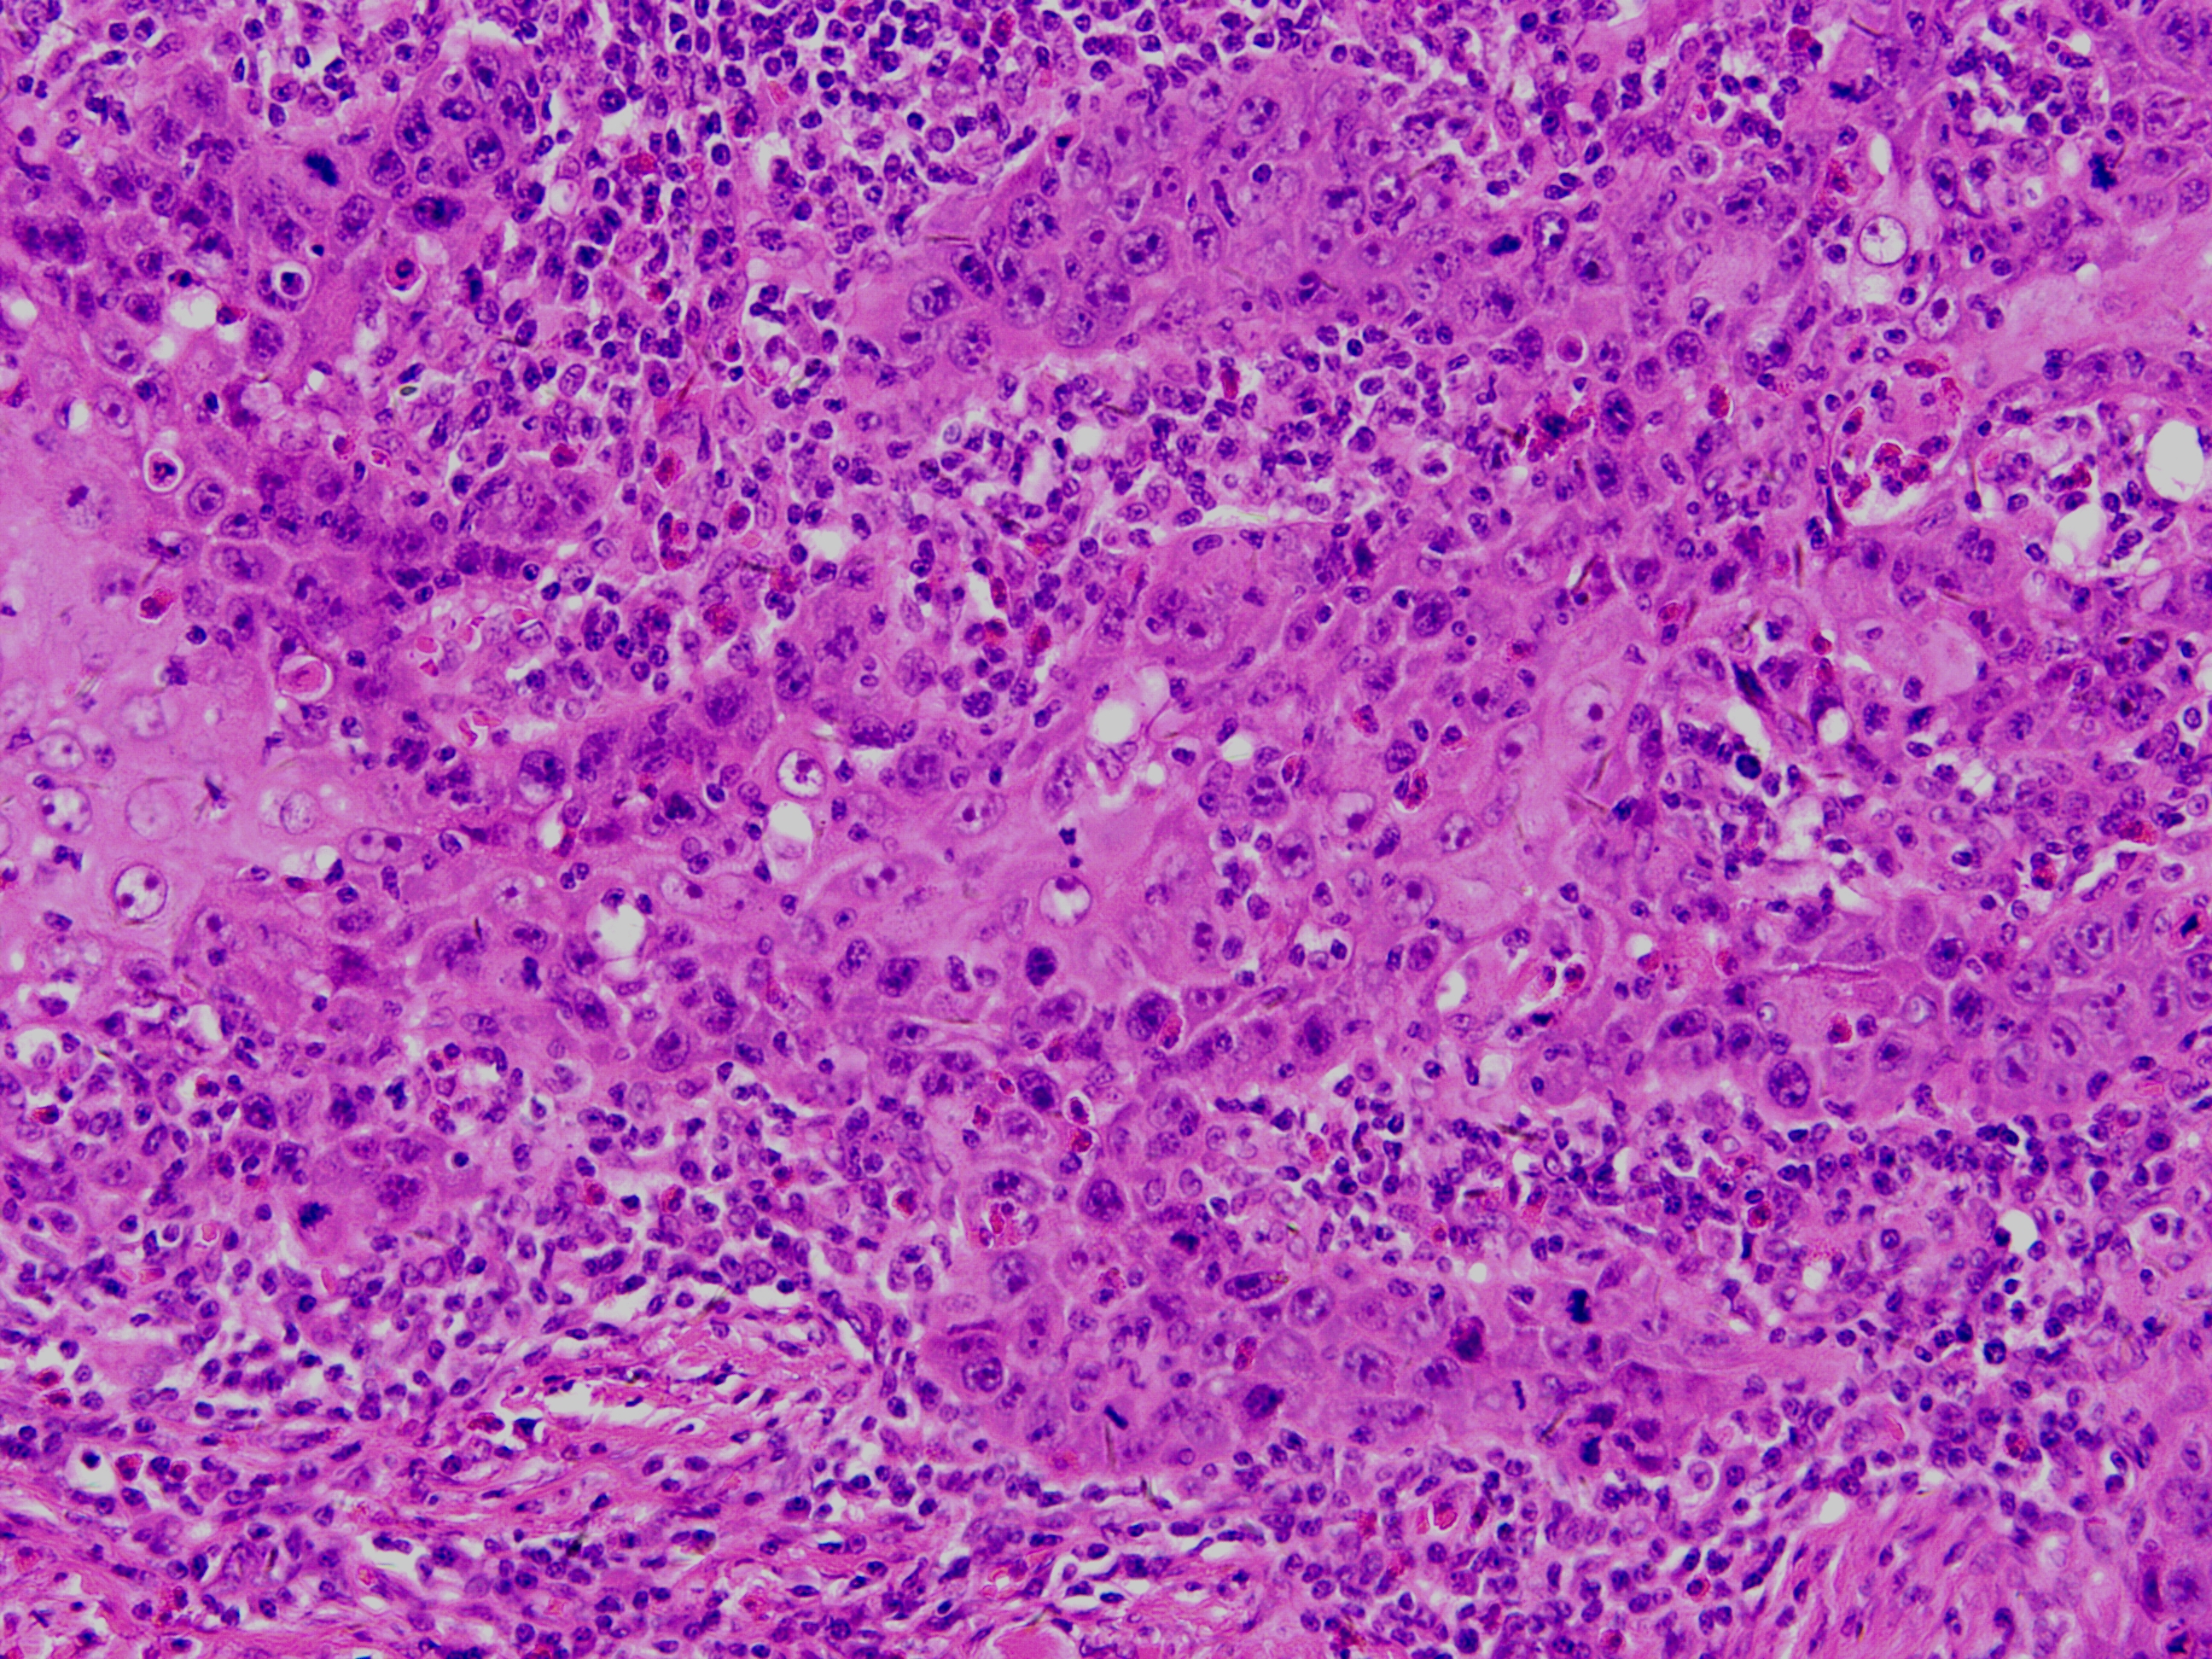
Figure 1. H&E, original magnification ×200.
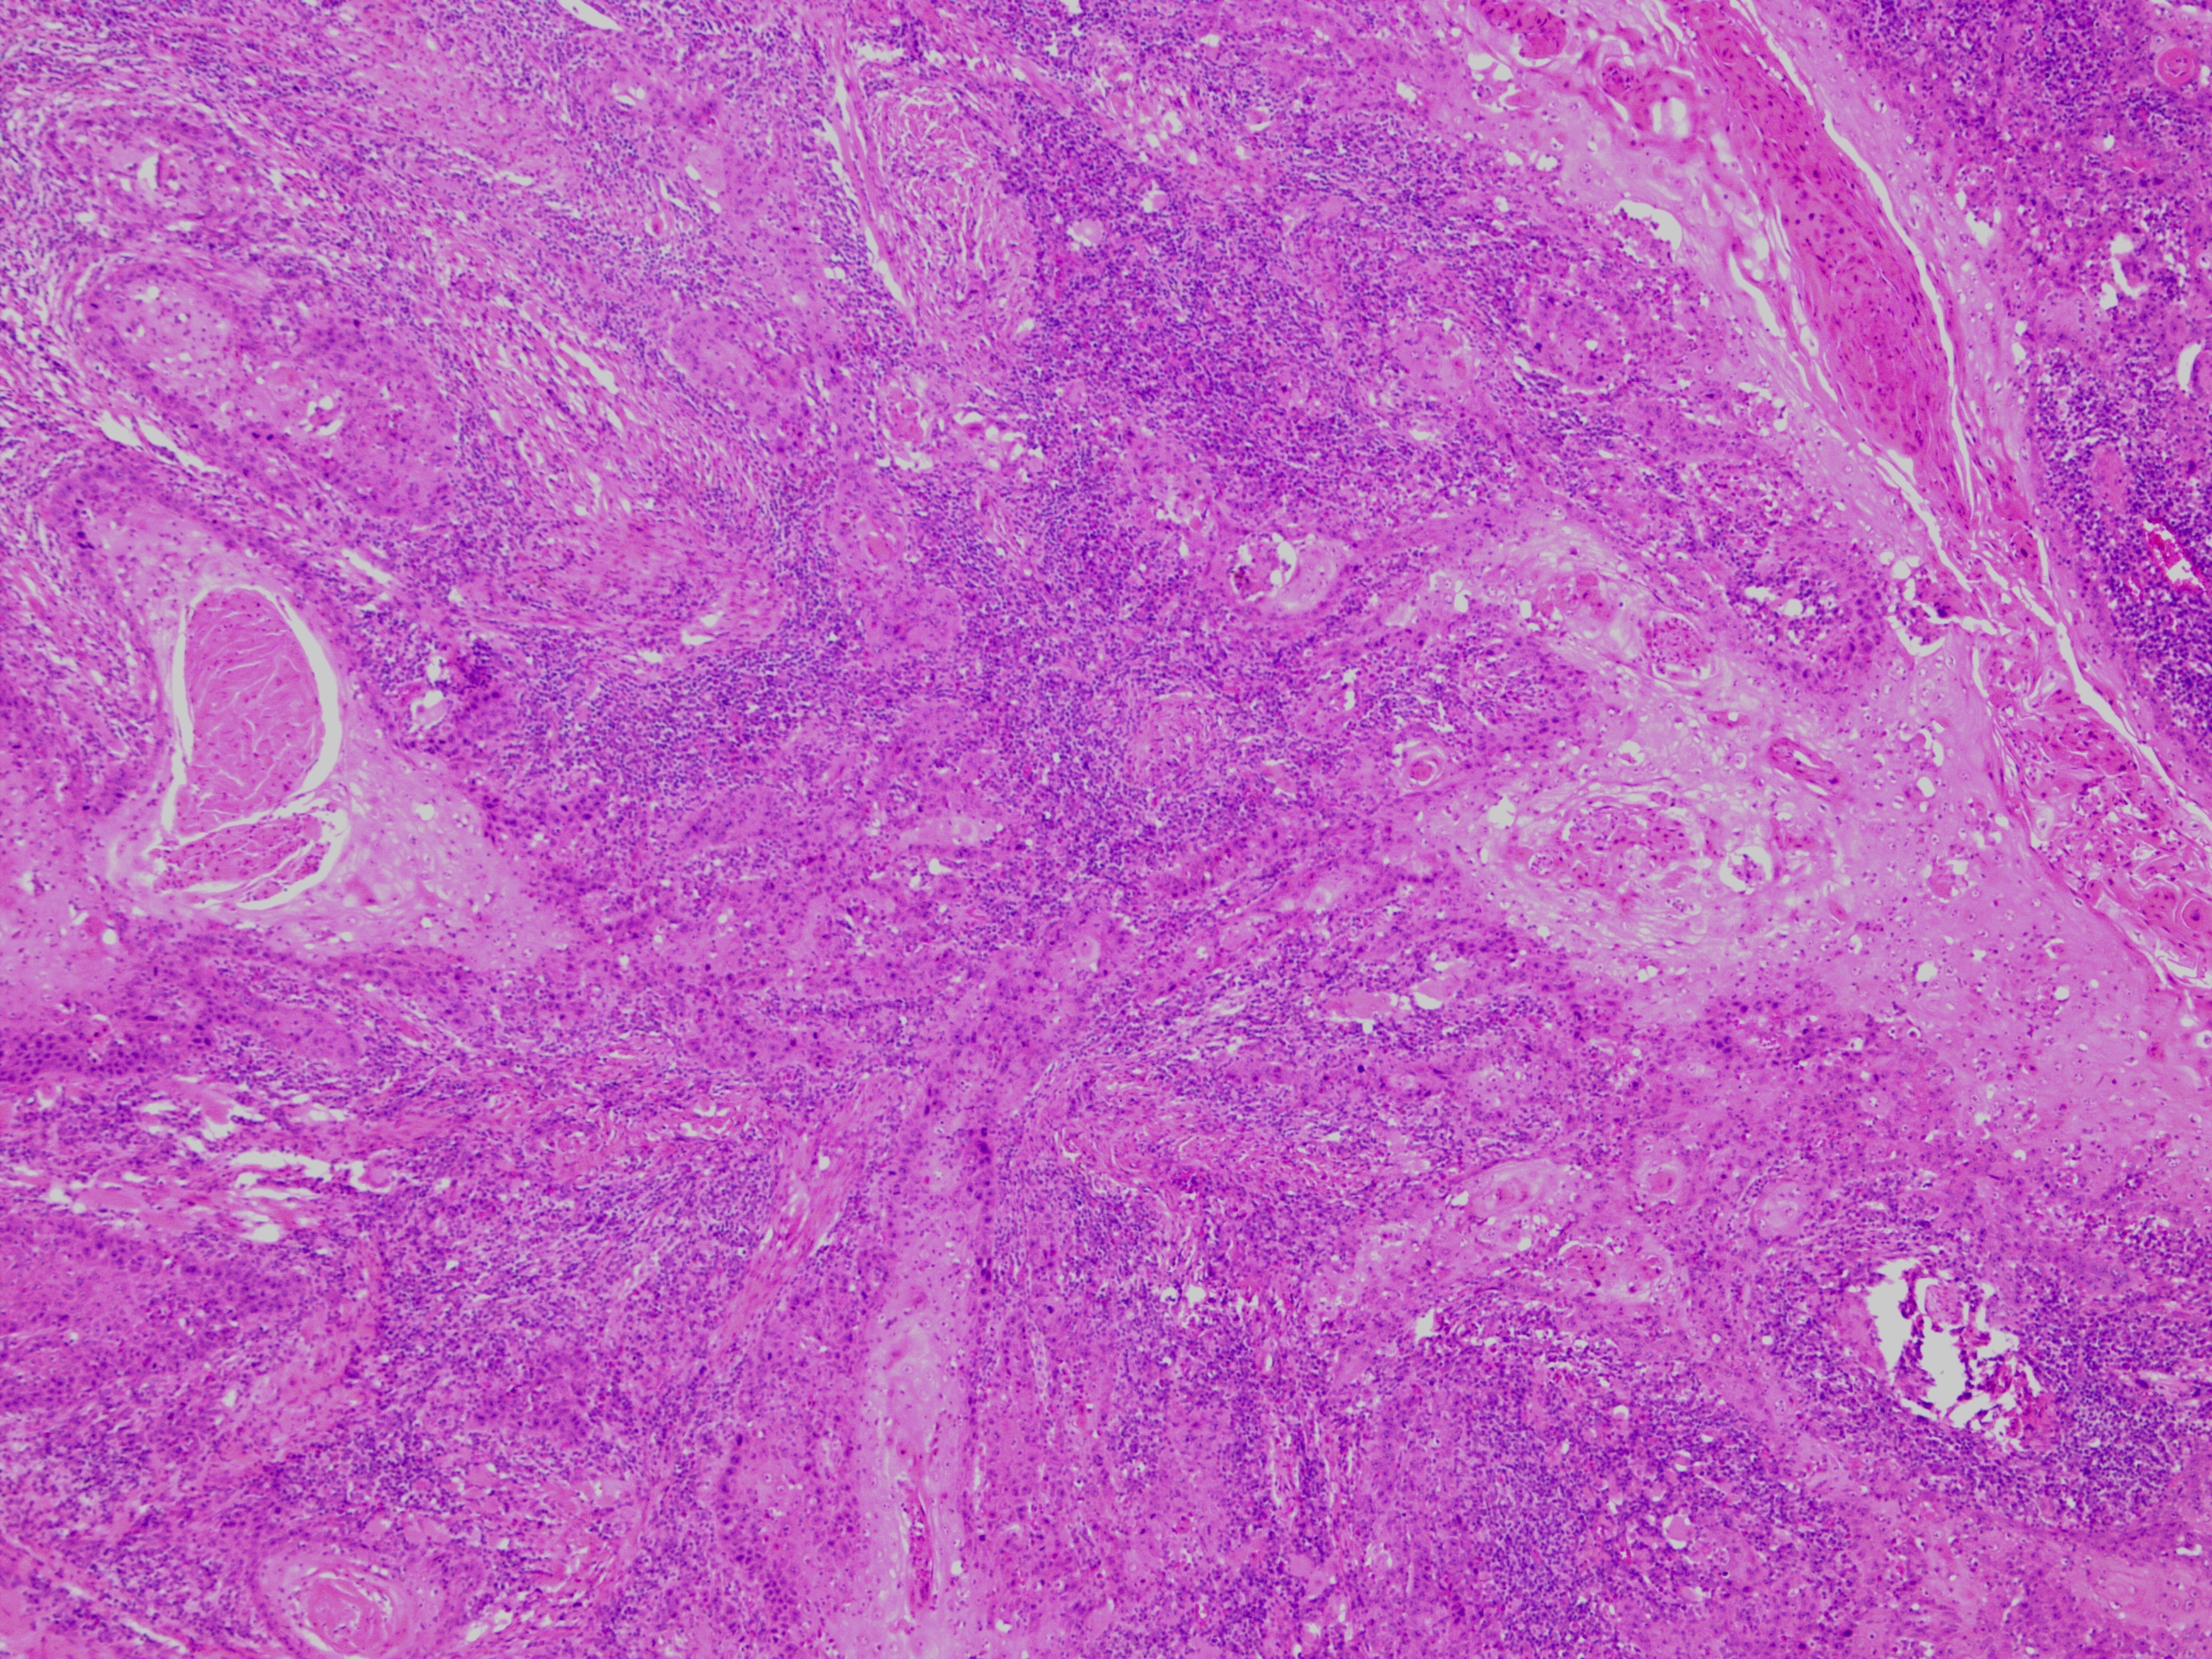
Figure 2. H&E, original magnification ×40.
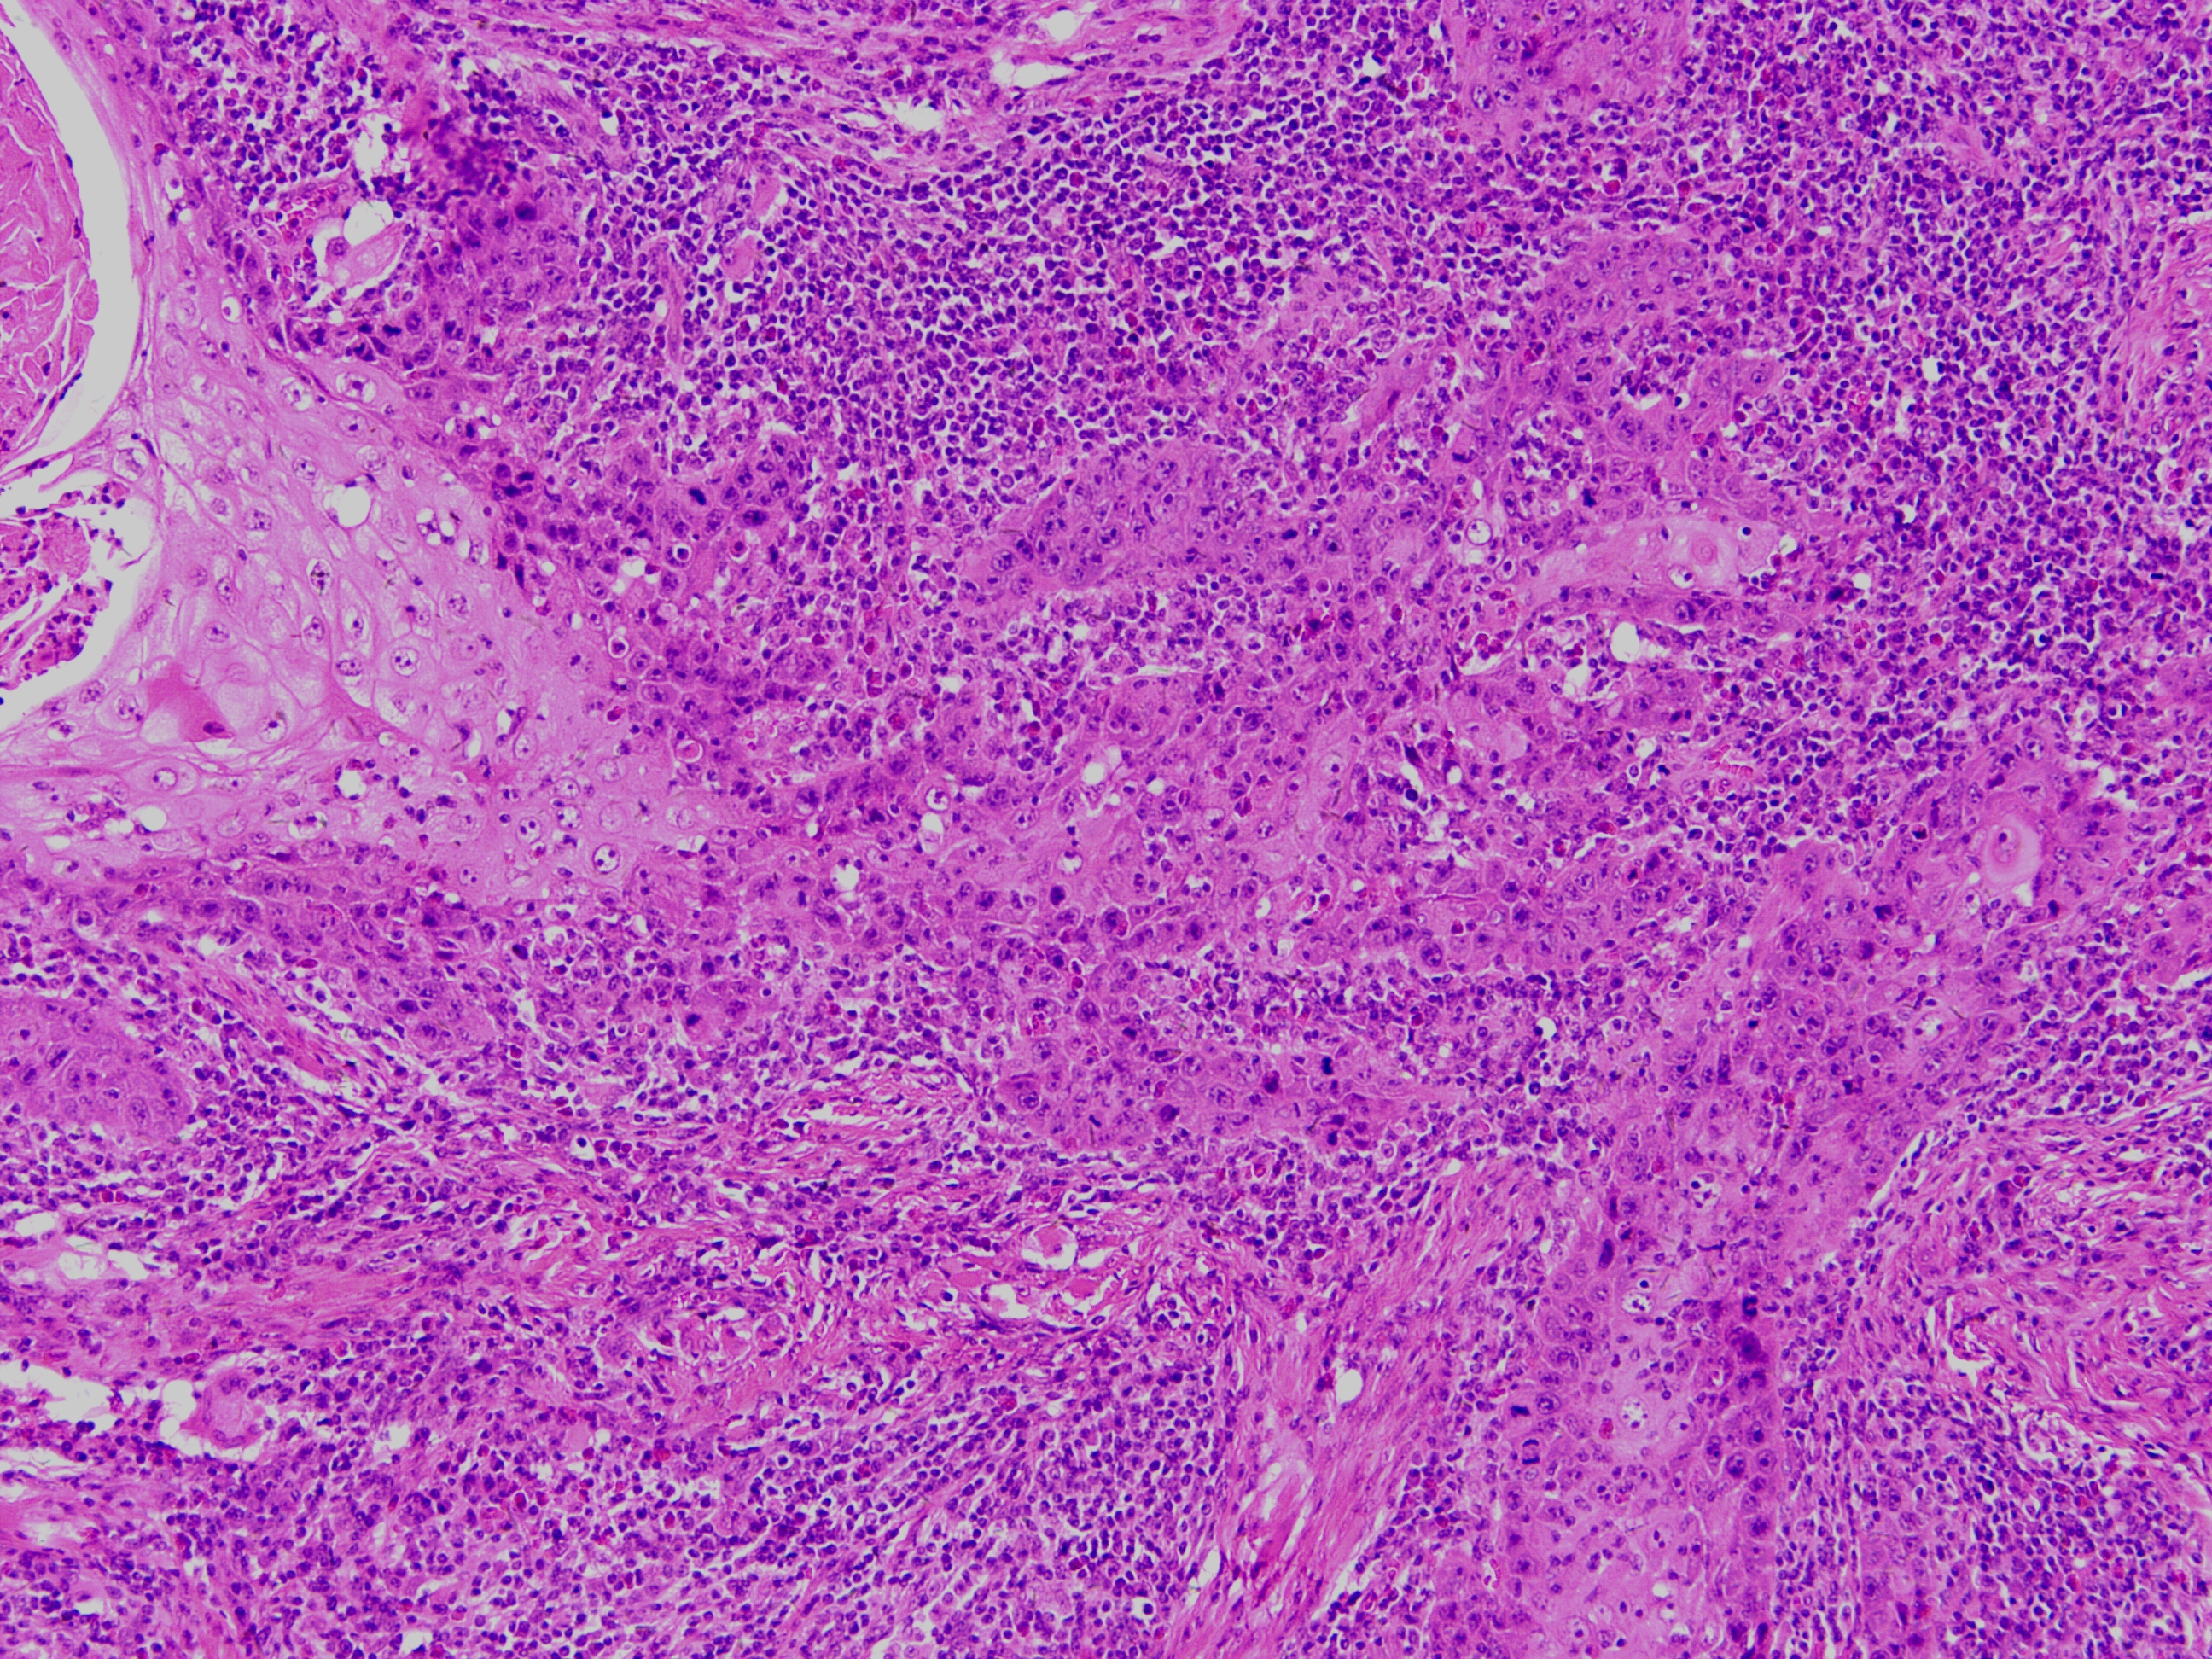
Figure 3. H&E, original magnification ×100.
Formalin-fixed, paraffin-embedded tissue from the tongue, stained with H&E; three views of one area from the center of the lesion.
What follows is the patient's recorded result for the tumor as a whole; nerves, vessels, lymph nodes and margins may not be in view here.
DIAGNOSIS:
Moderately differentiated oral squamous cell carcinoma.
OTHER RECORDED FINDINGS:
There is no record of intravascular tumor emboli, perineural invasion or regional lymph node metastasis. The surgical margin was clear of tumor.